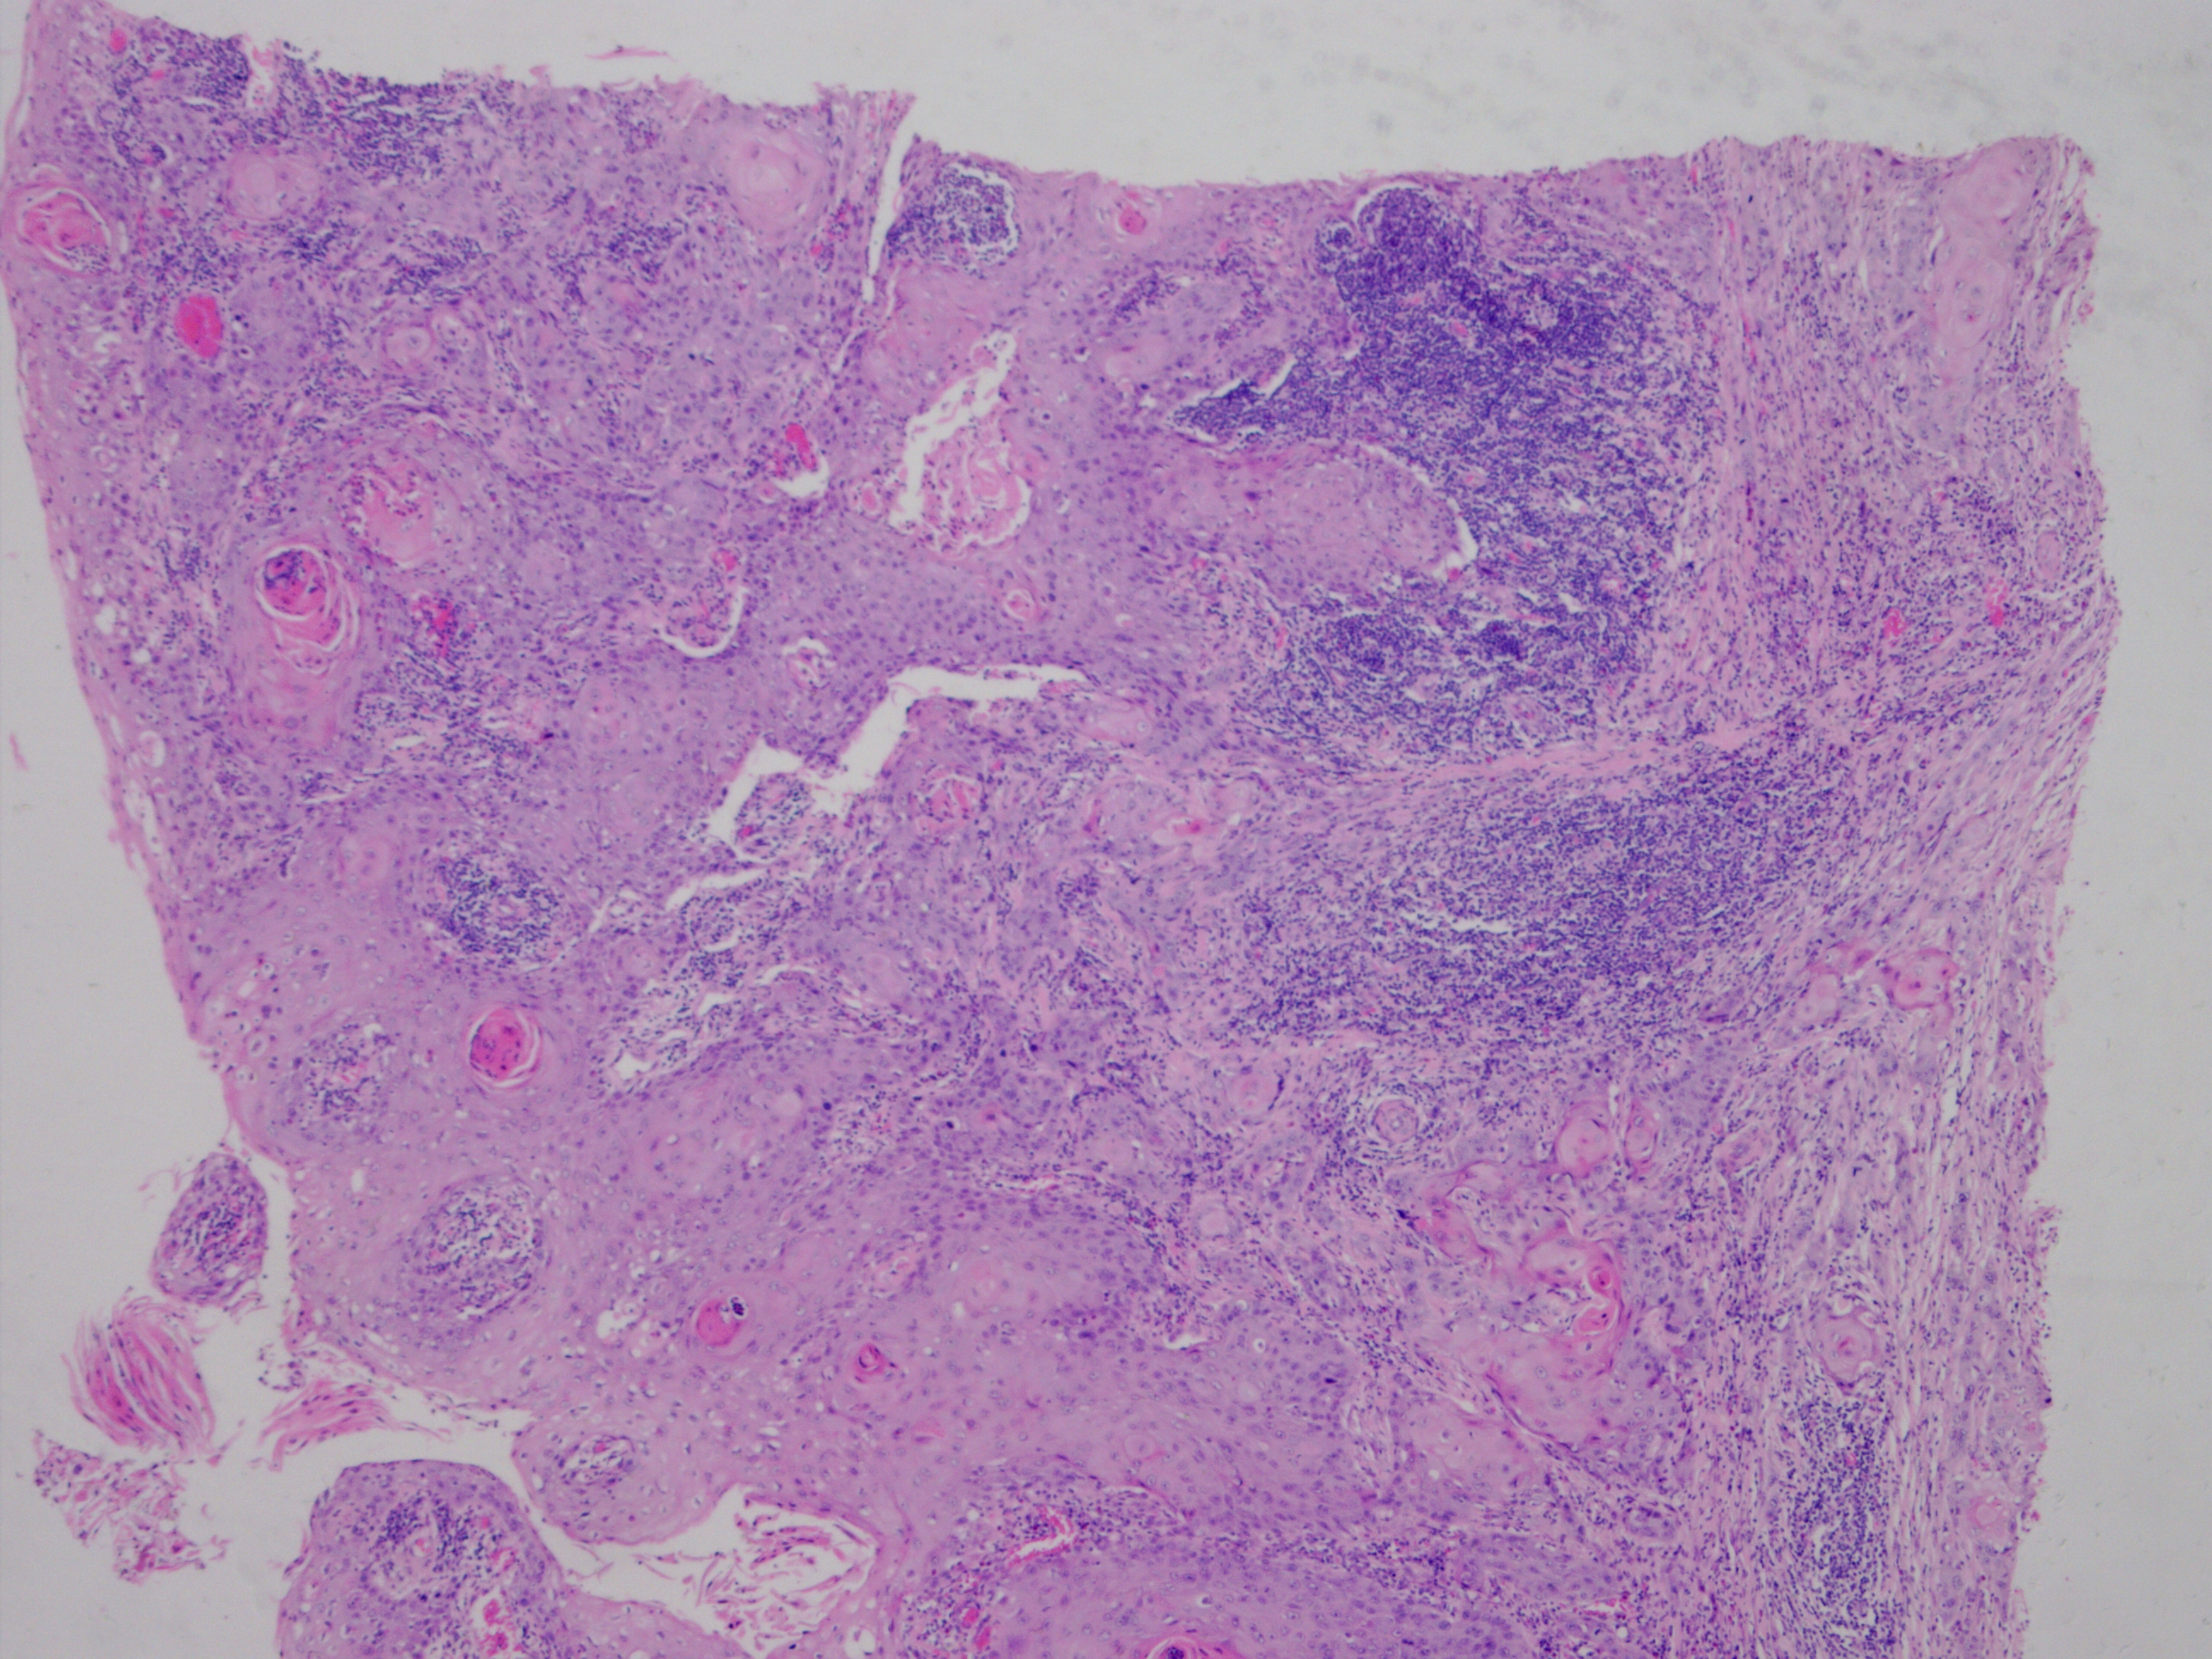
Above: original magnification x40.
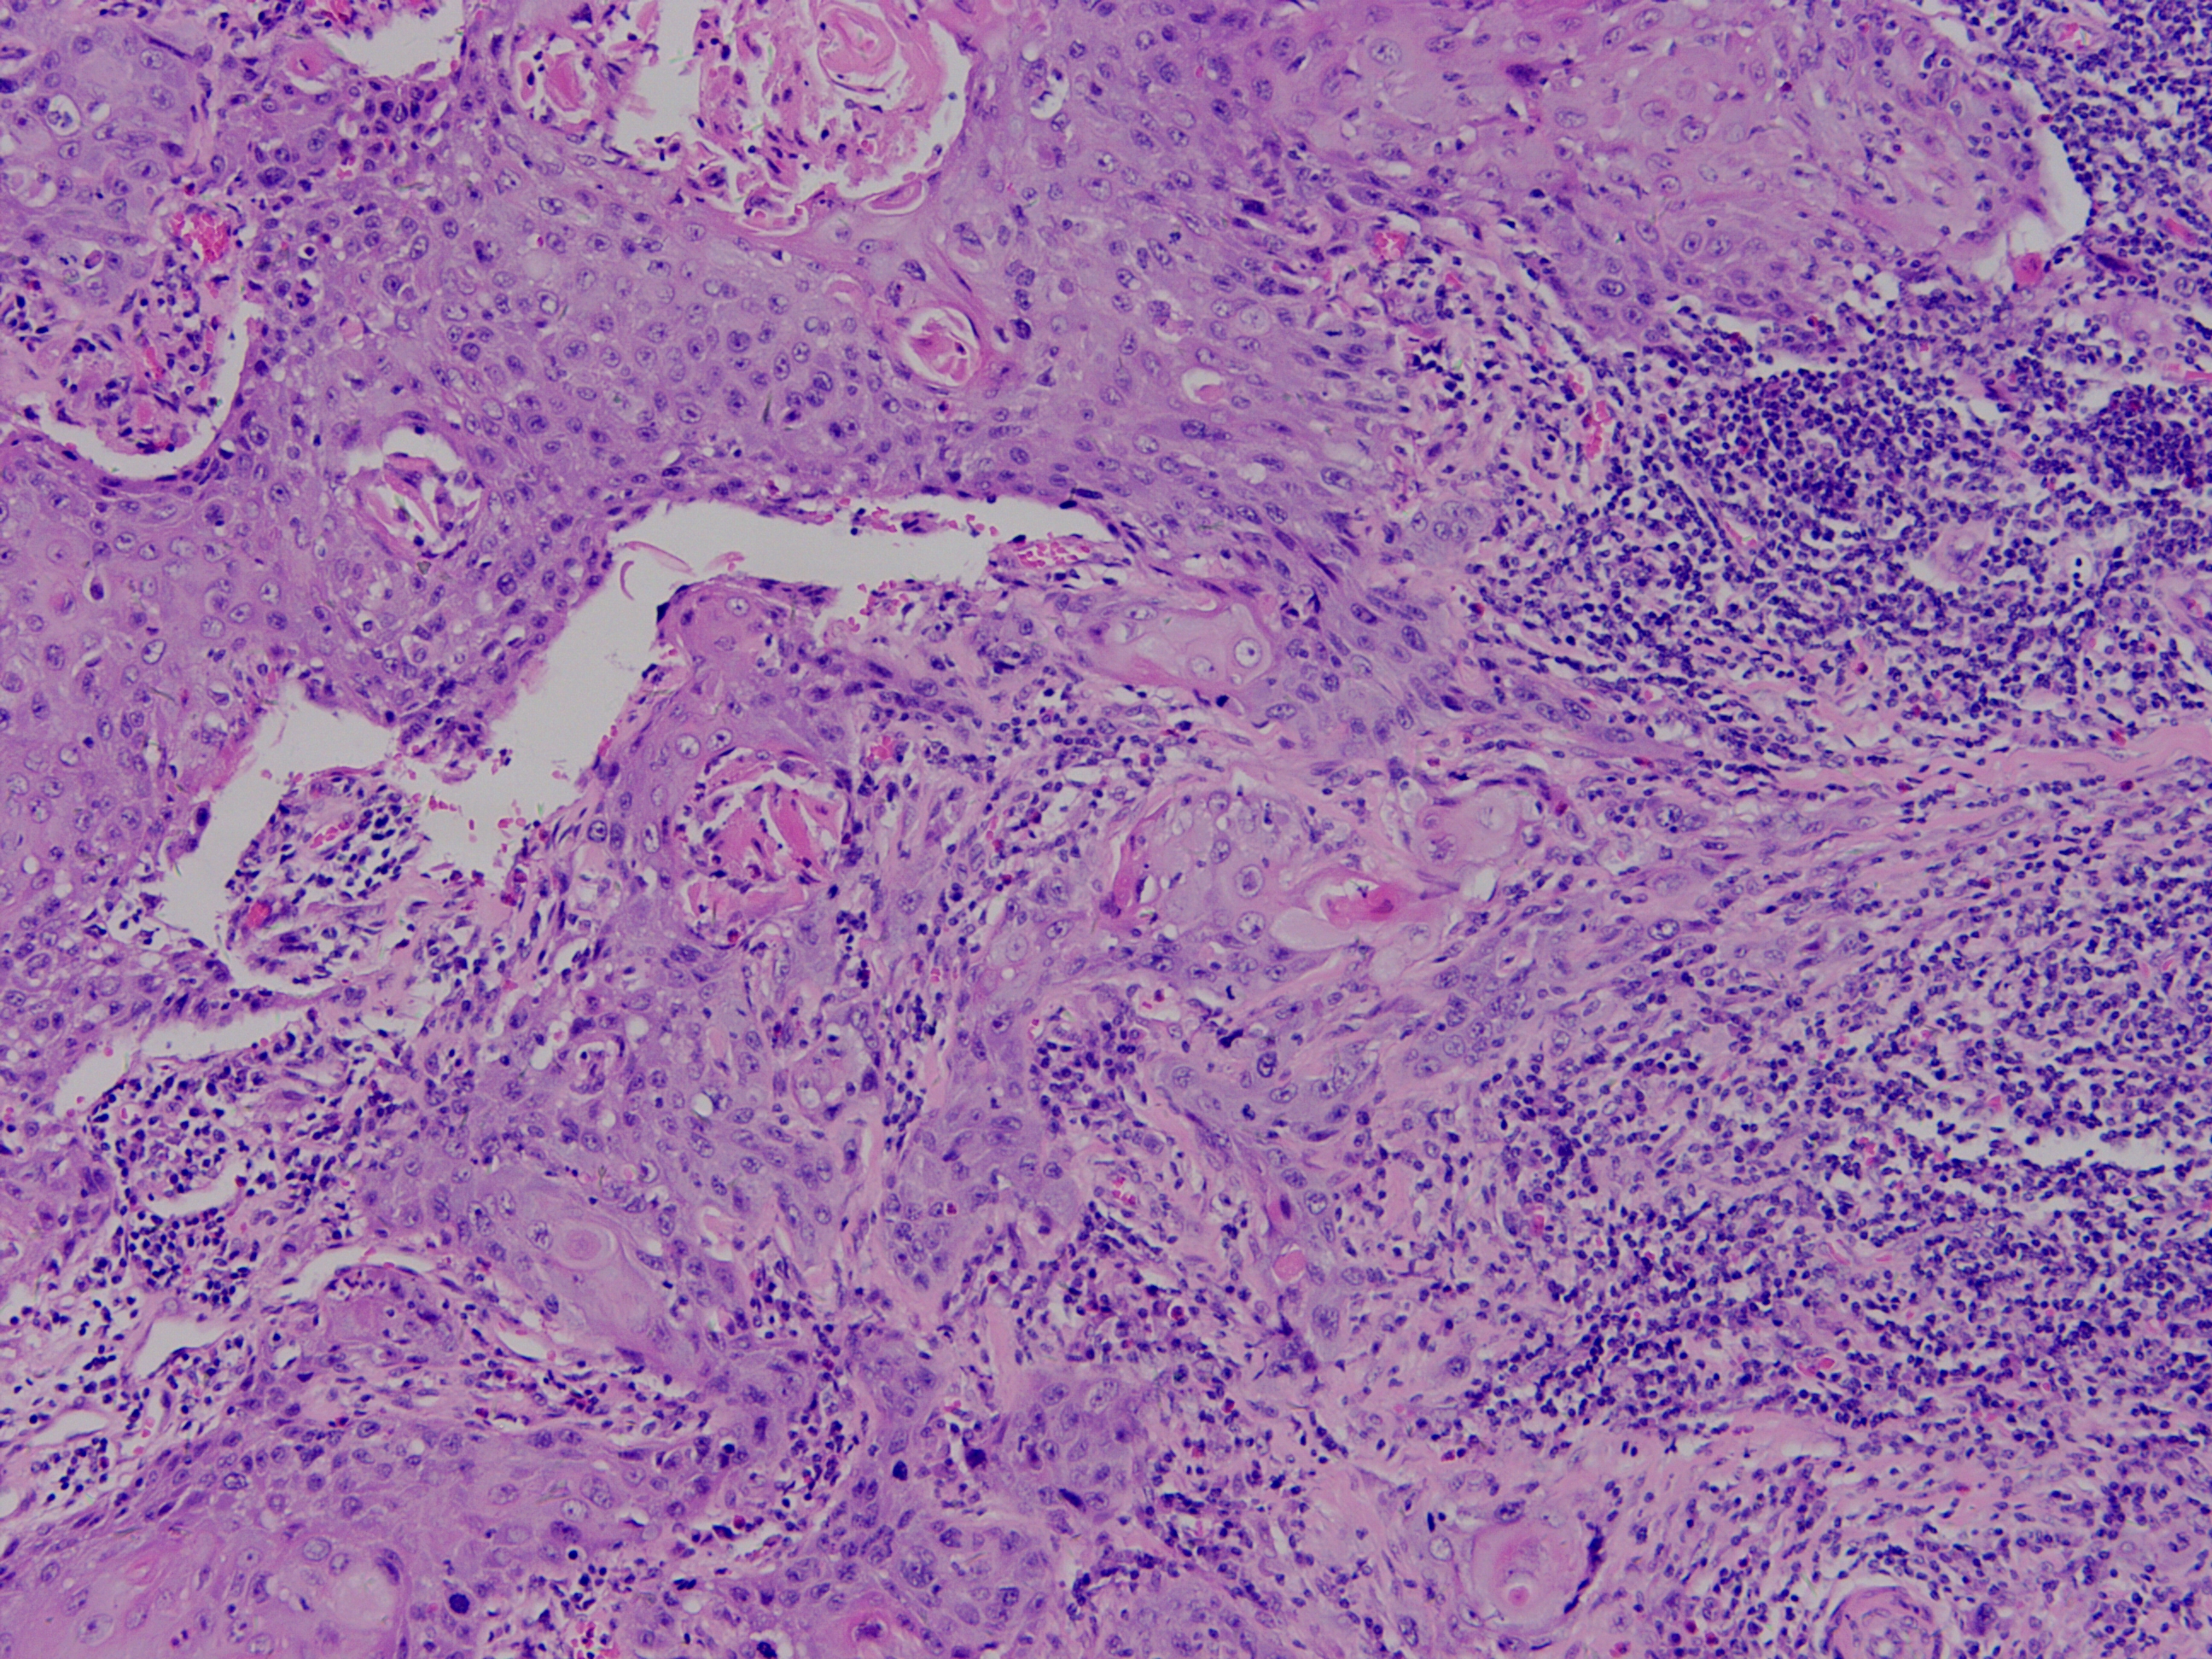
Above: original magnification x100.
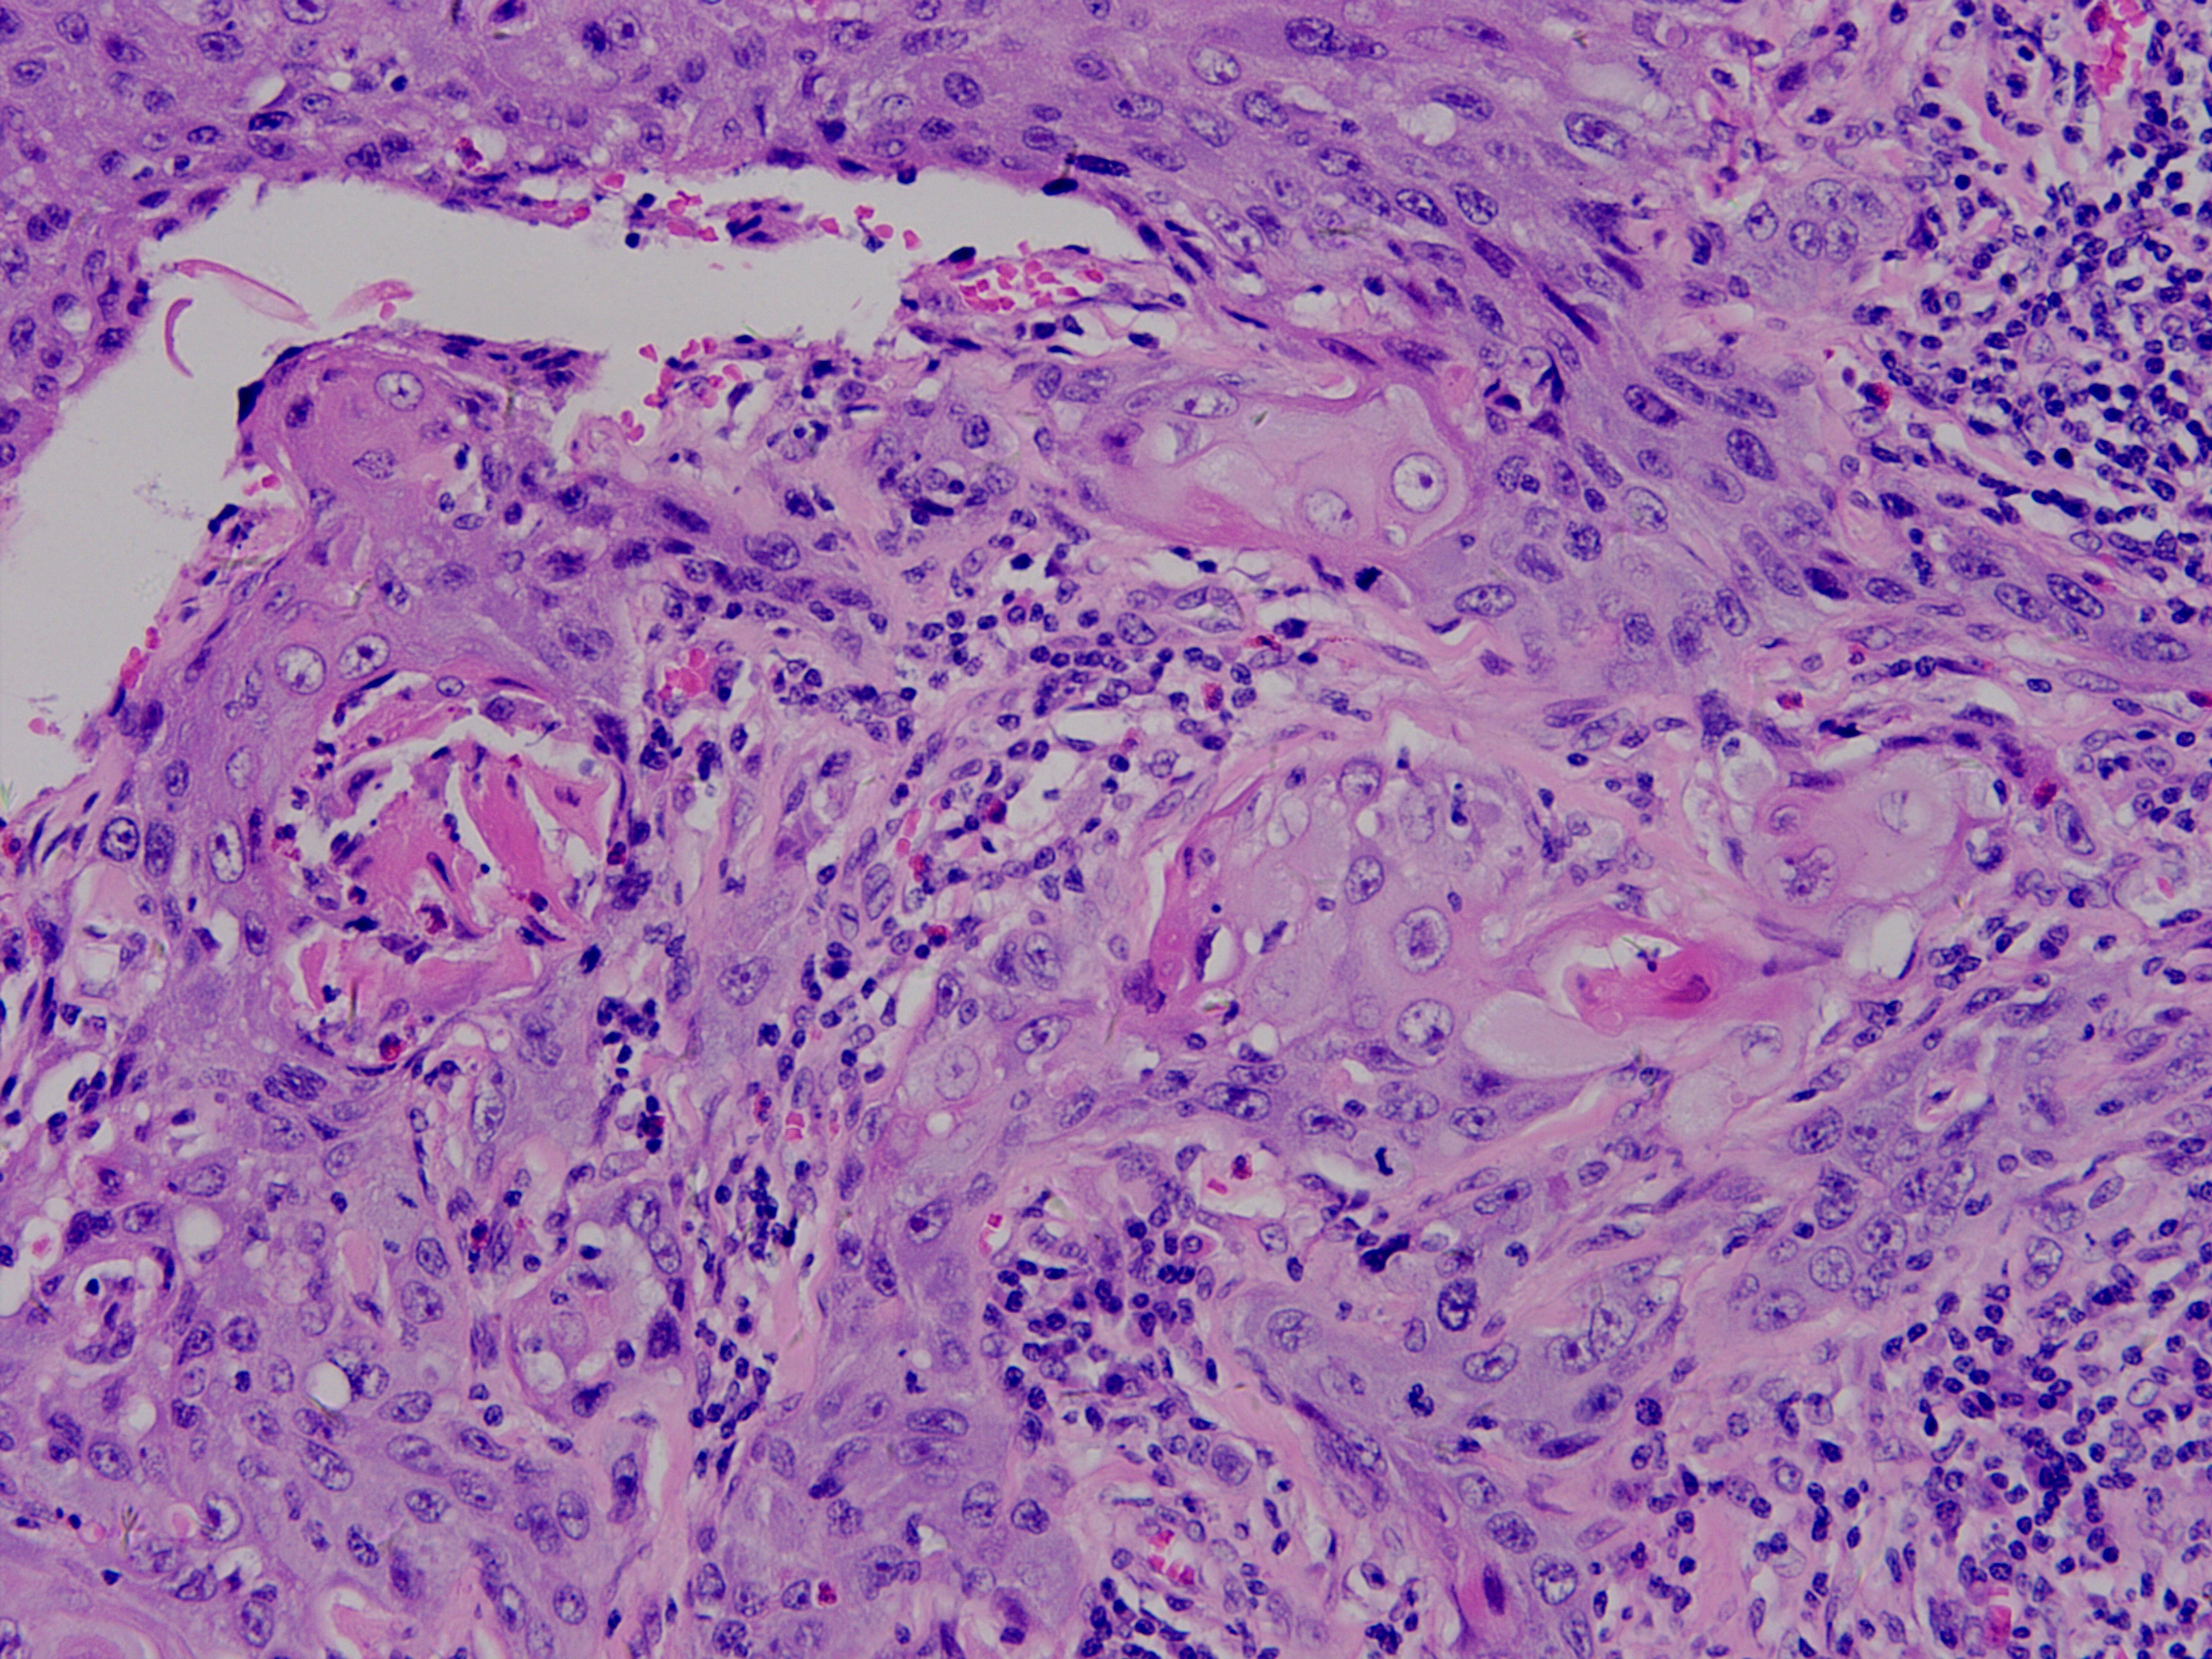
Above: original magnification x200.
Paraffin section from the buccal mucosa, H&E: three microscope photos from the tumor core.
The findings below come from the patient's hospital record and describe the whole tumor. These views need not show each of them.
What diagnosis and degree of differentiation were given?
Moderately differentiated squamous cell carcinoma of the buccal mucosa.
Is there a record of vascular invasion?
No, none was recorded.
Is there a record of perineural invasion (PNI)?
Yes, this was recorded.
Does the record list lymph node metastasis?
Yes.
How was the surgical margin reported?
Negative.